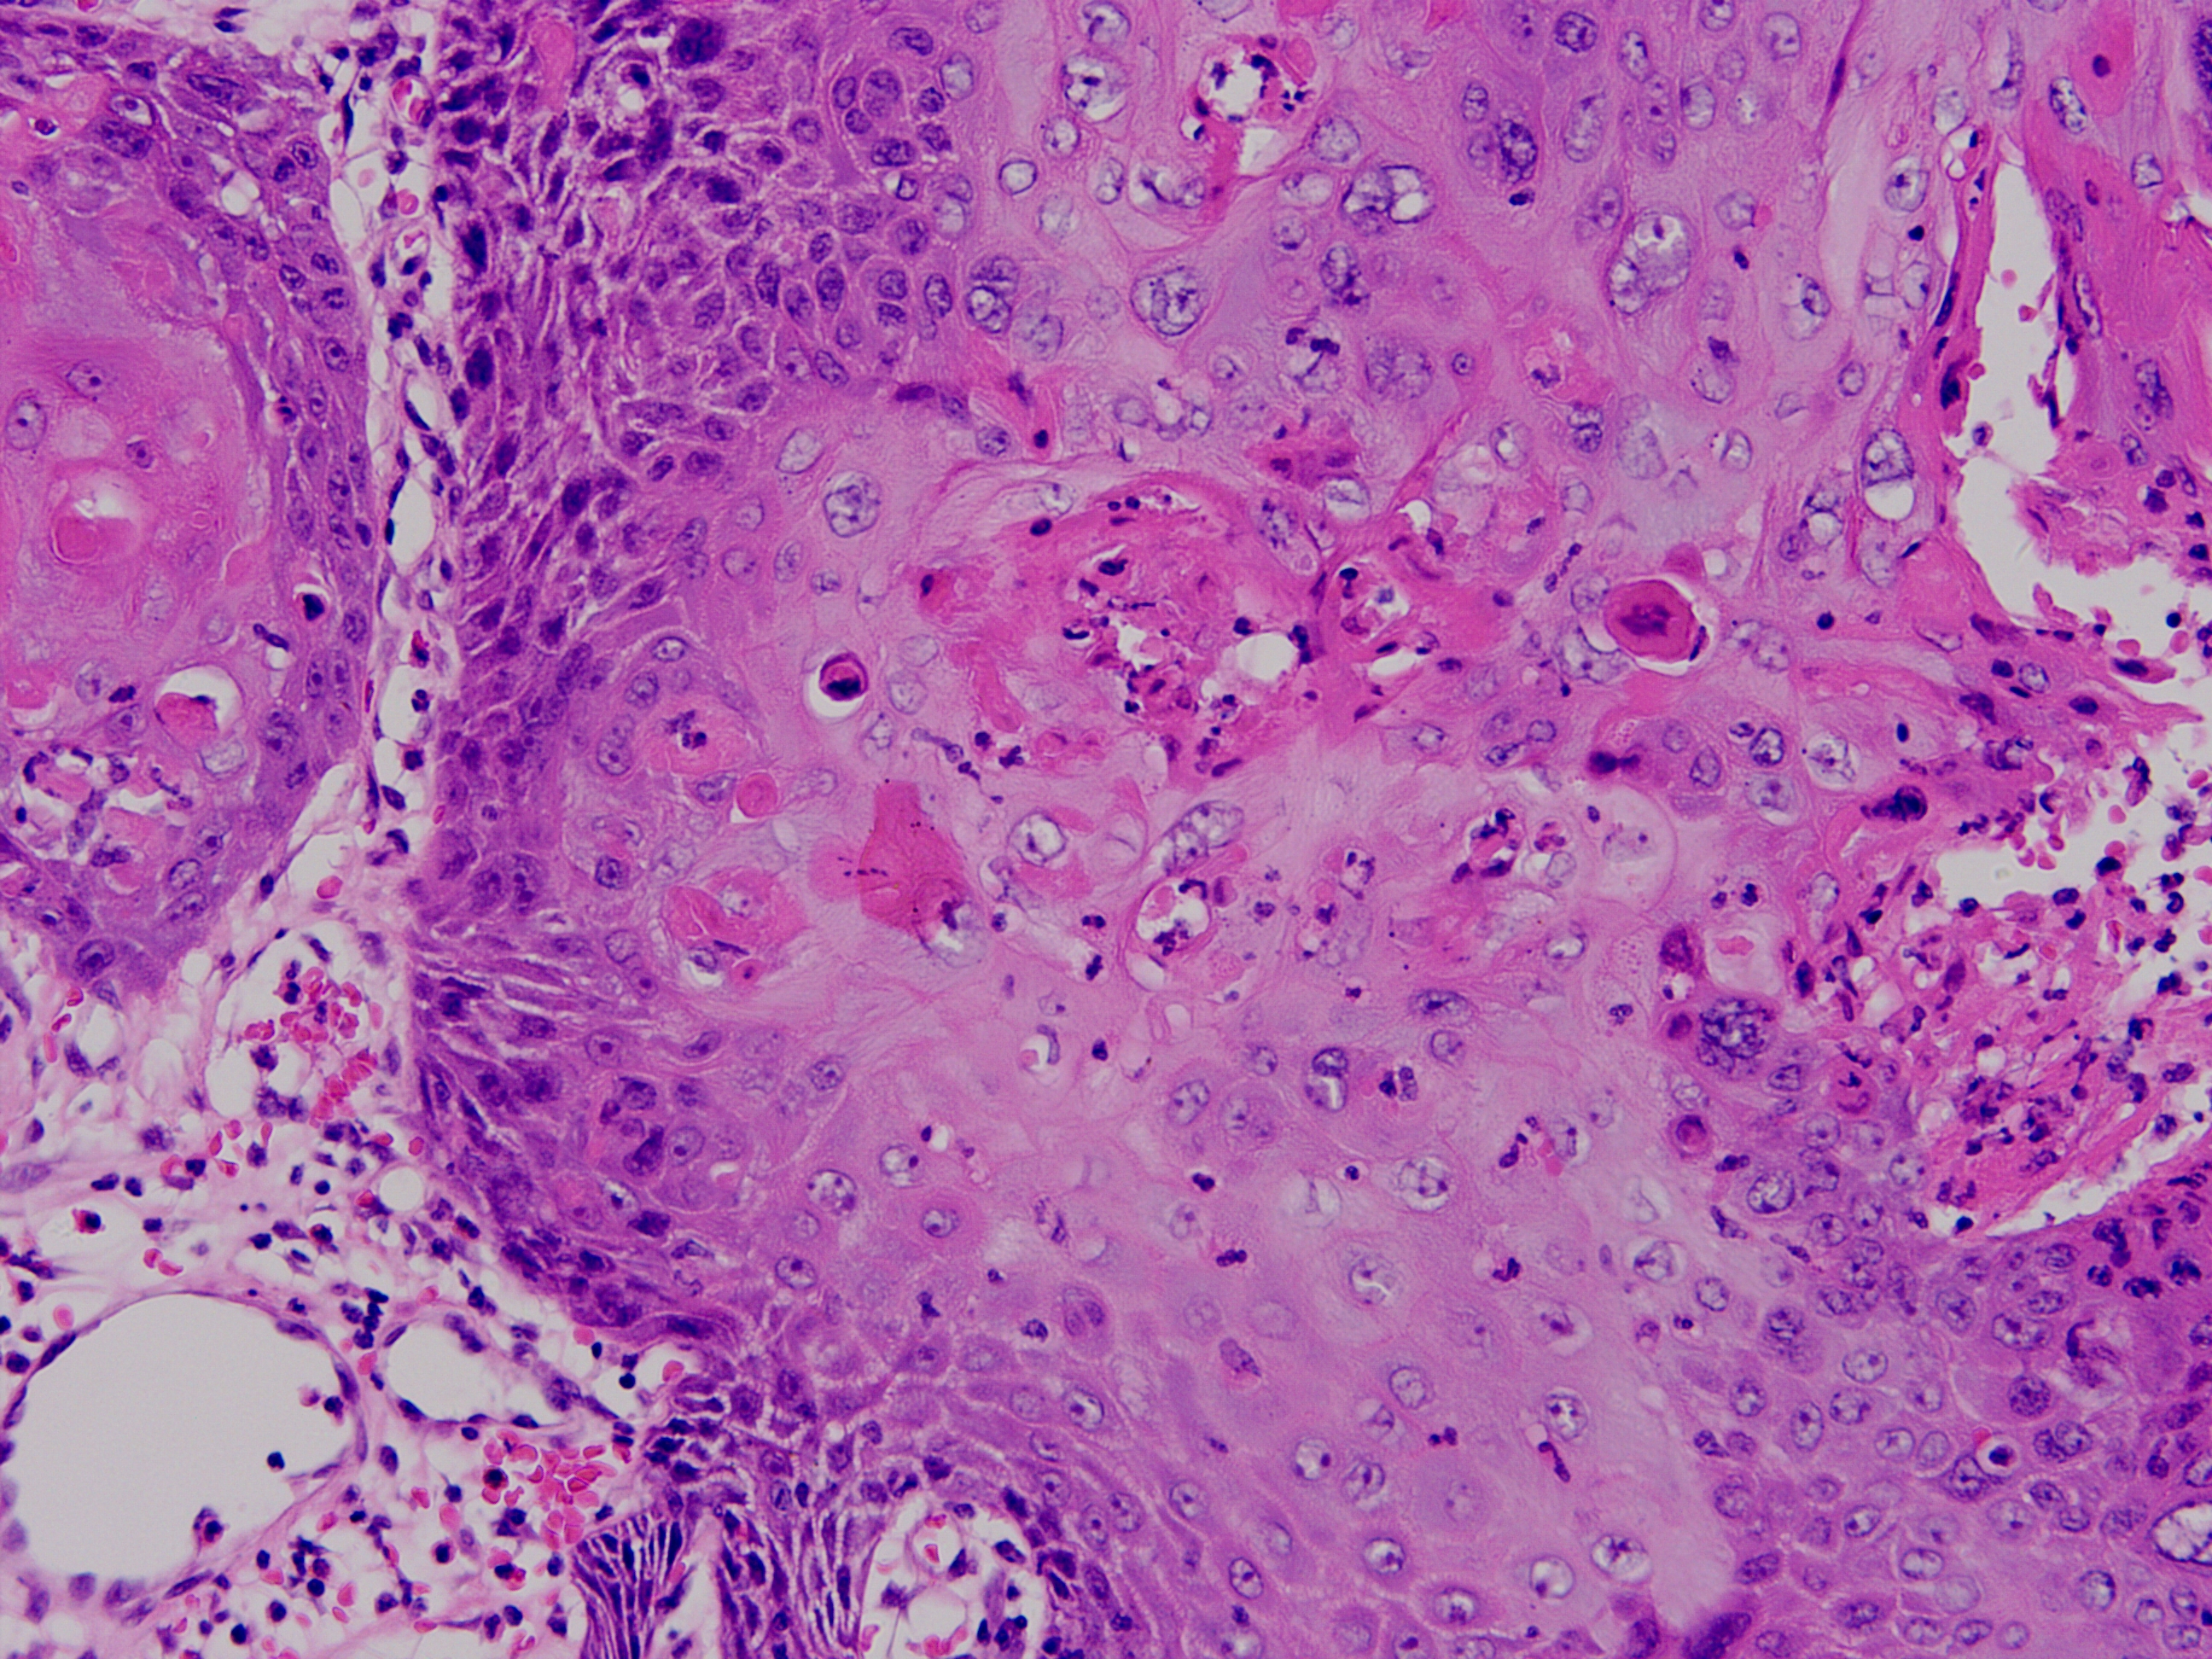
Figure 1. H&E, original magnification ×200.
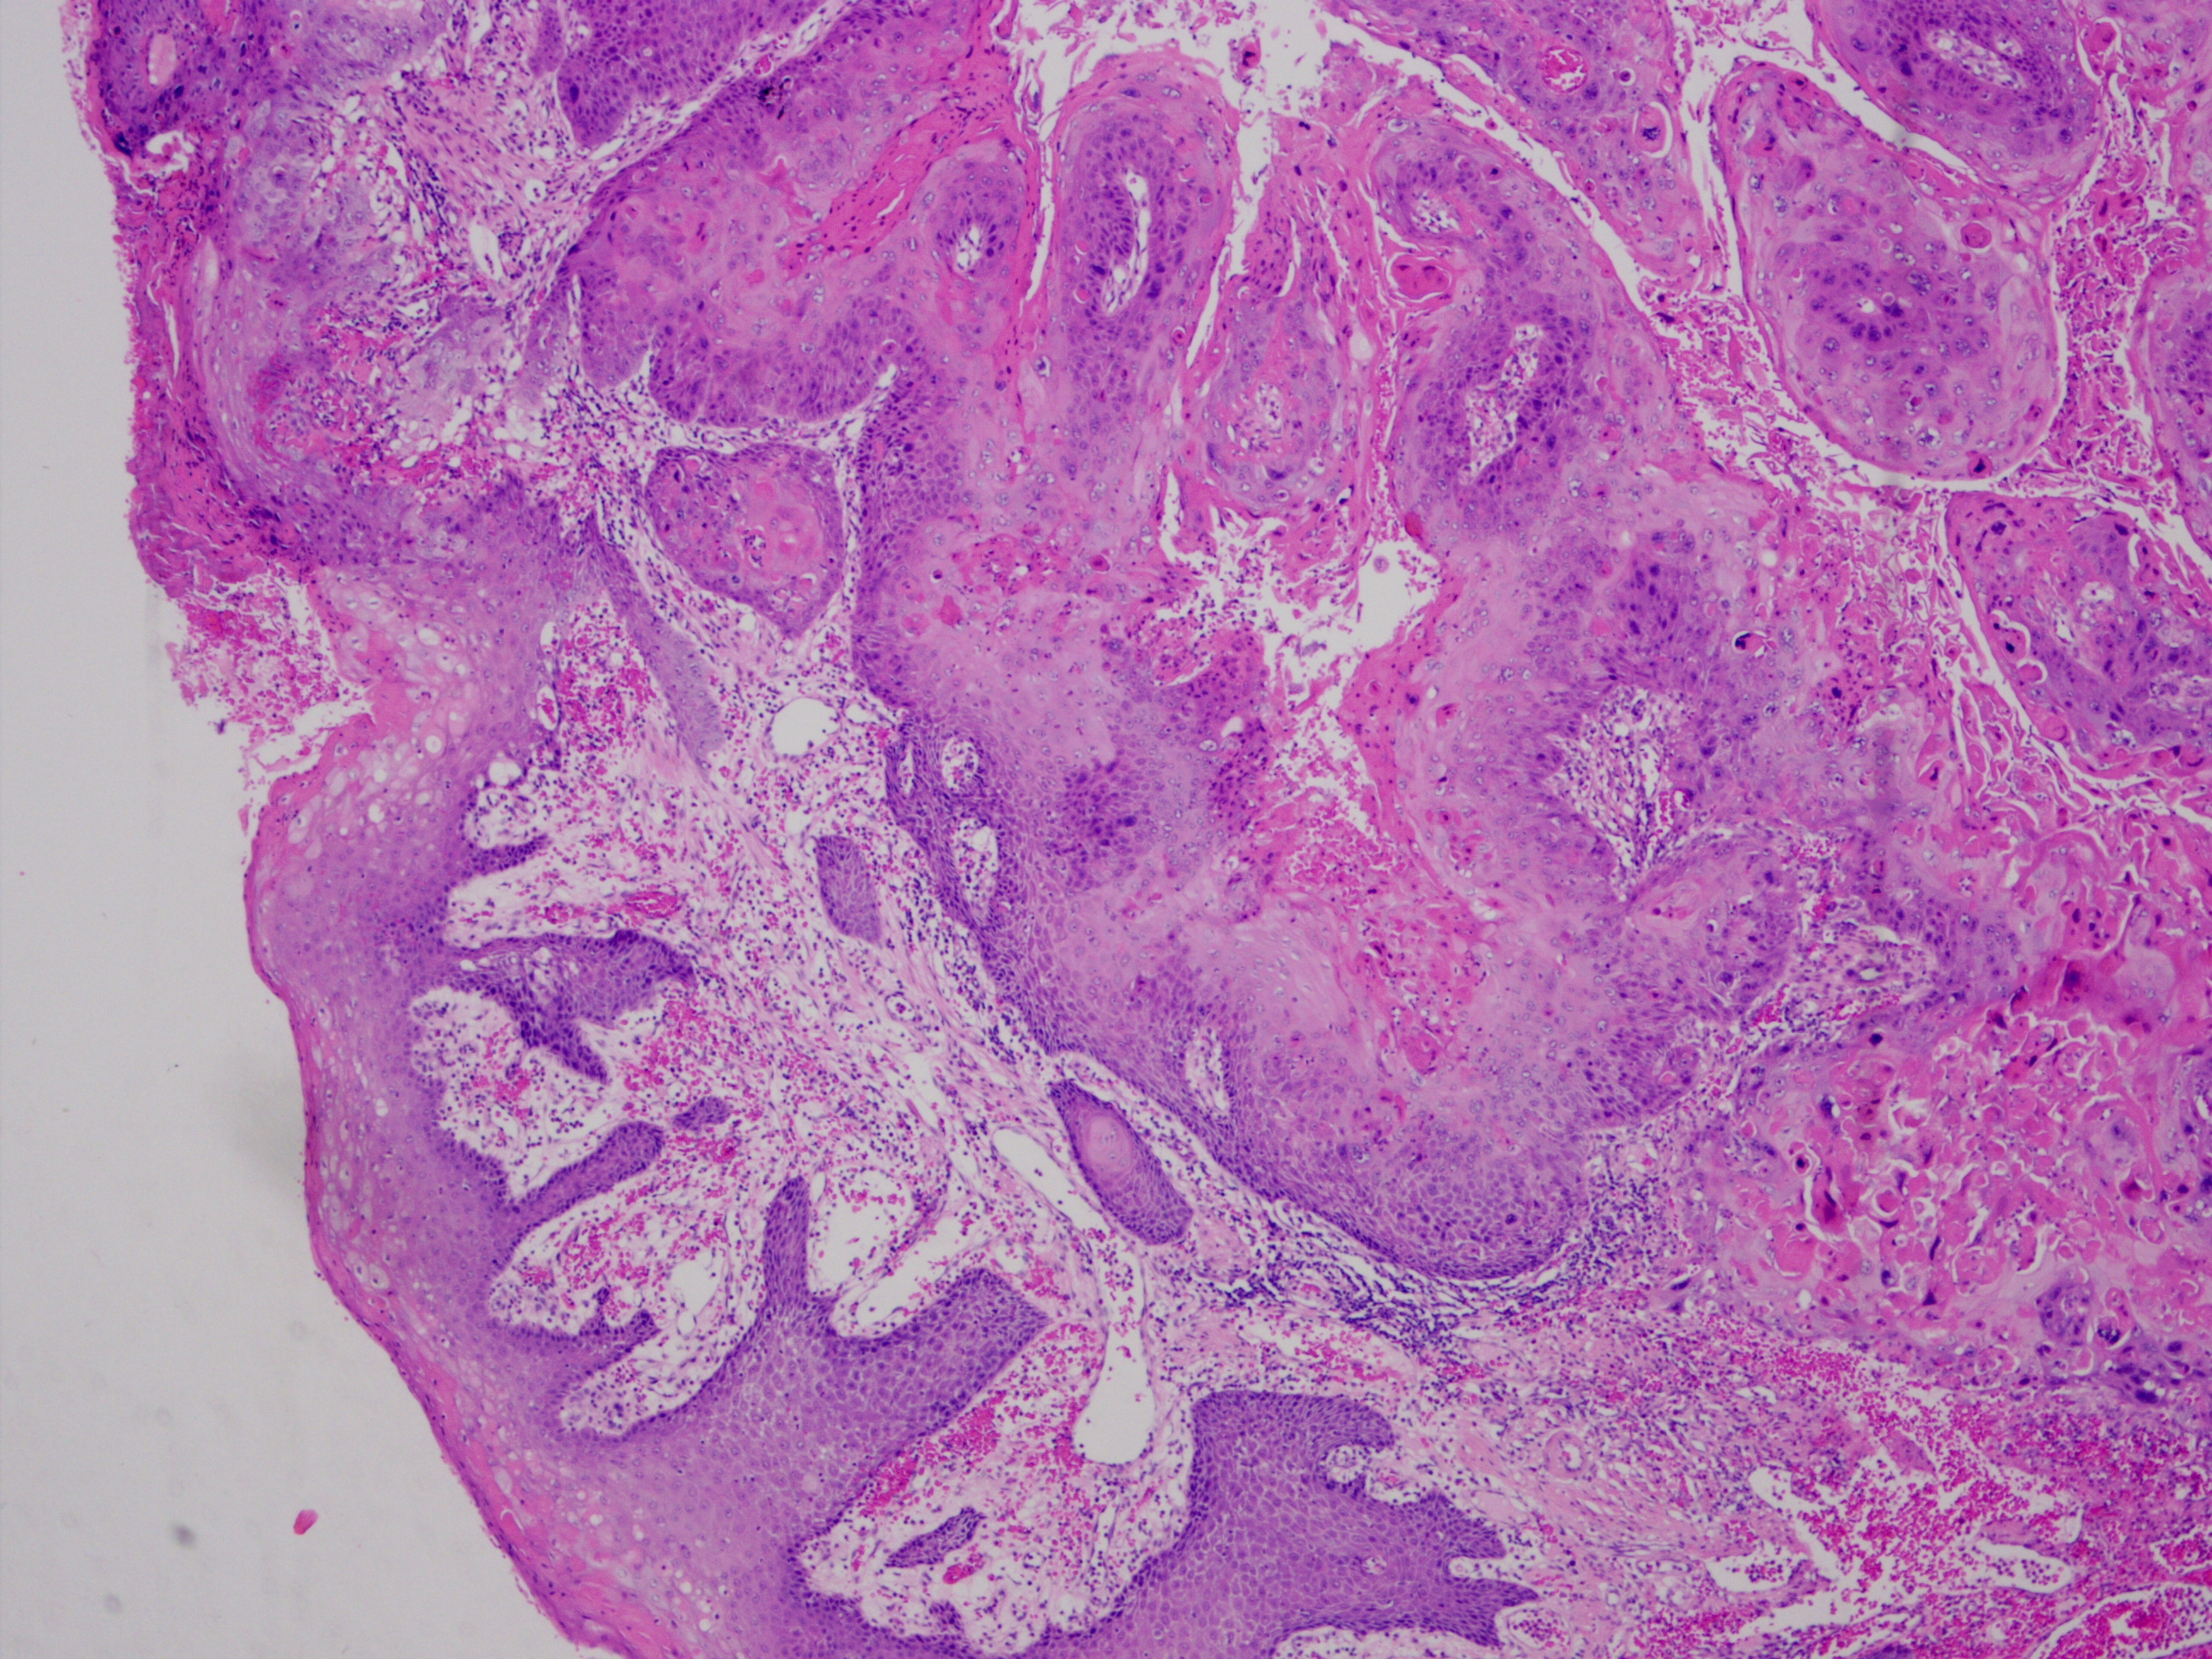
Figure 2. H&E, original magnification ×40.
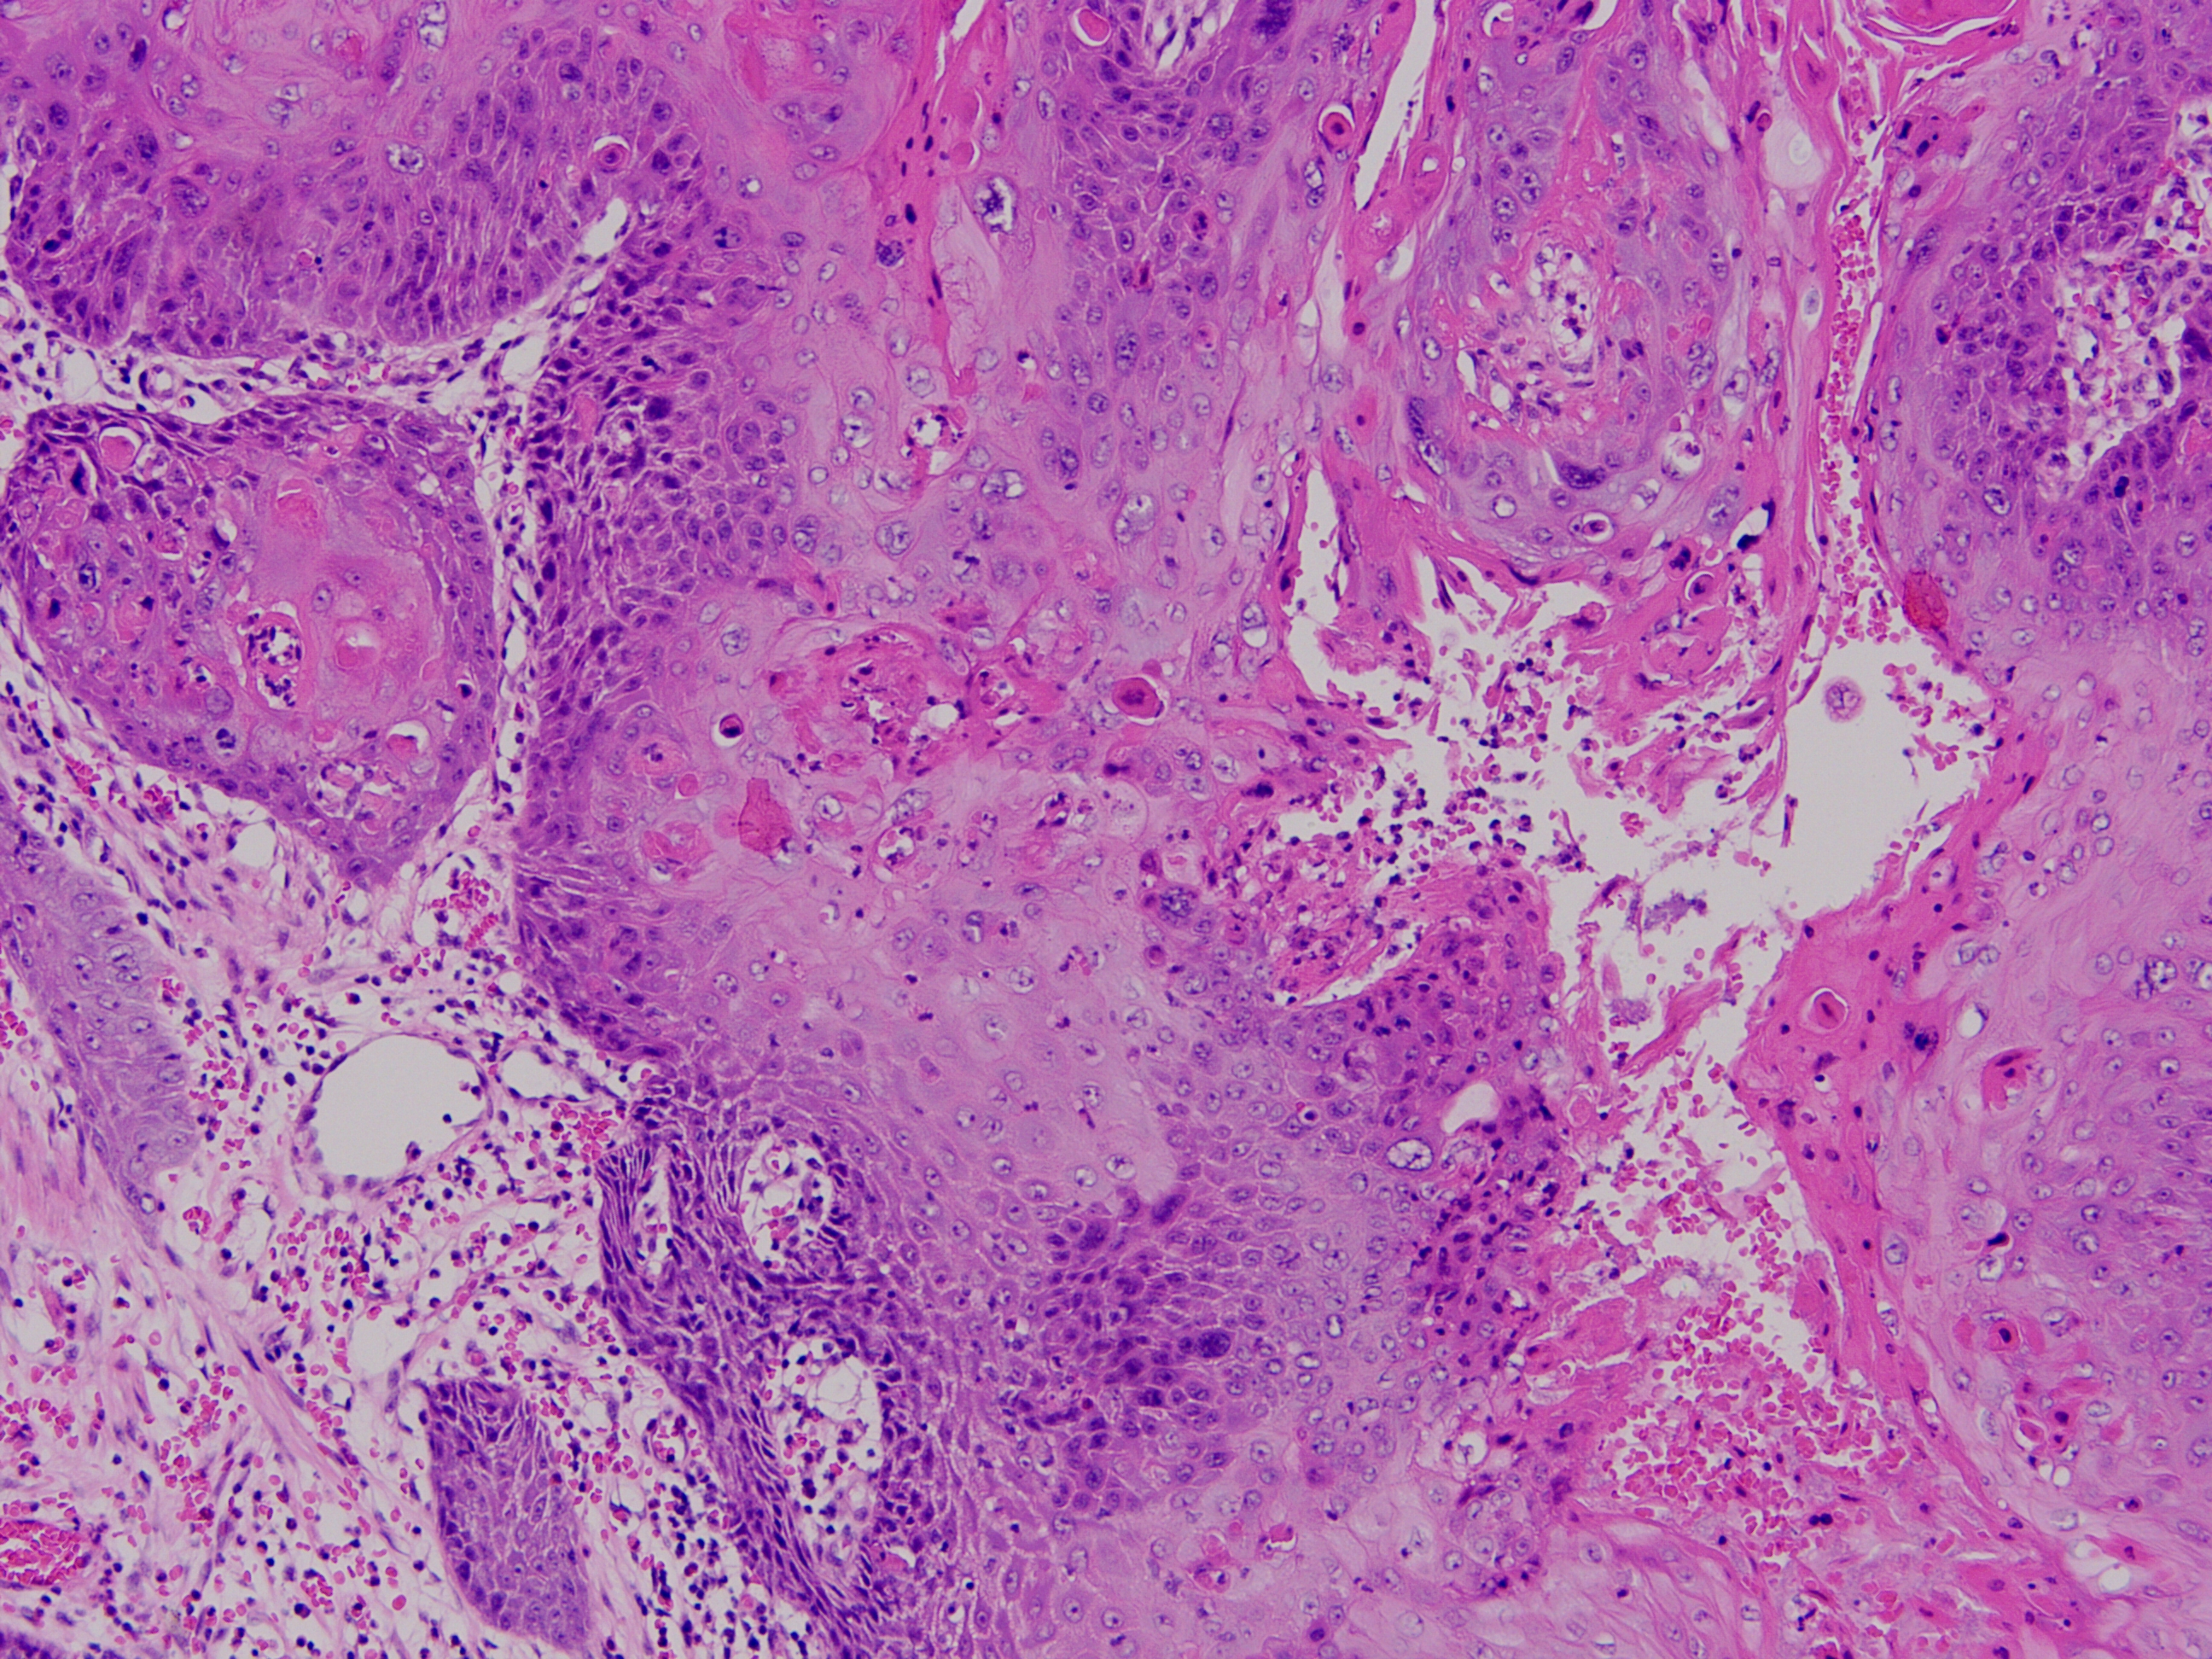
Figure 3. H&E, original magnification ×100.
Hematoxylin and eosin section from the oropharynx or palate, with the lesion photographed through the microscope.
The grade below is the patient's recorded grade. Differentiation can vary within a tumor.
{
  "diagnosis": "squamous cell carcinoma",
  "differentiation": "moderately differentiated"
}